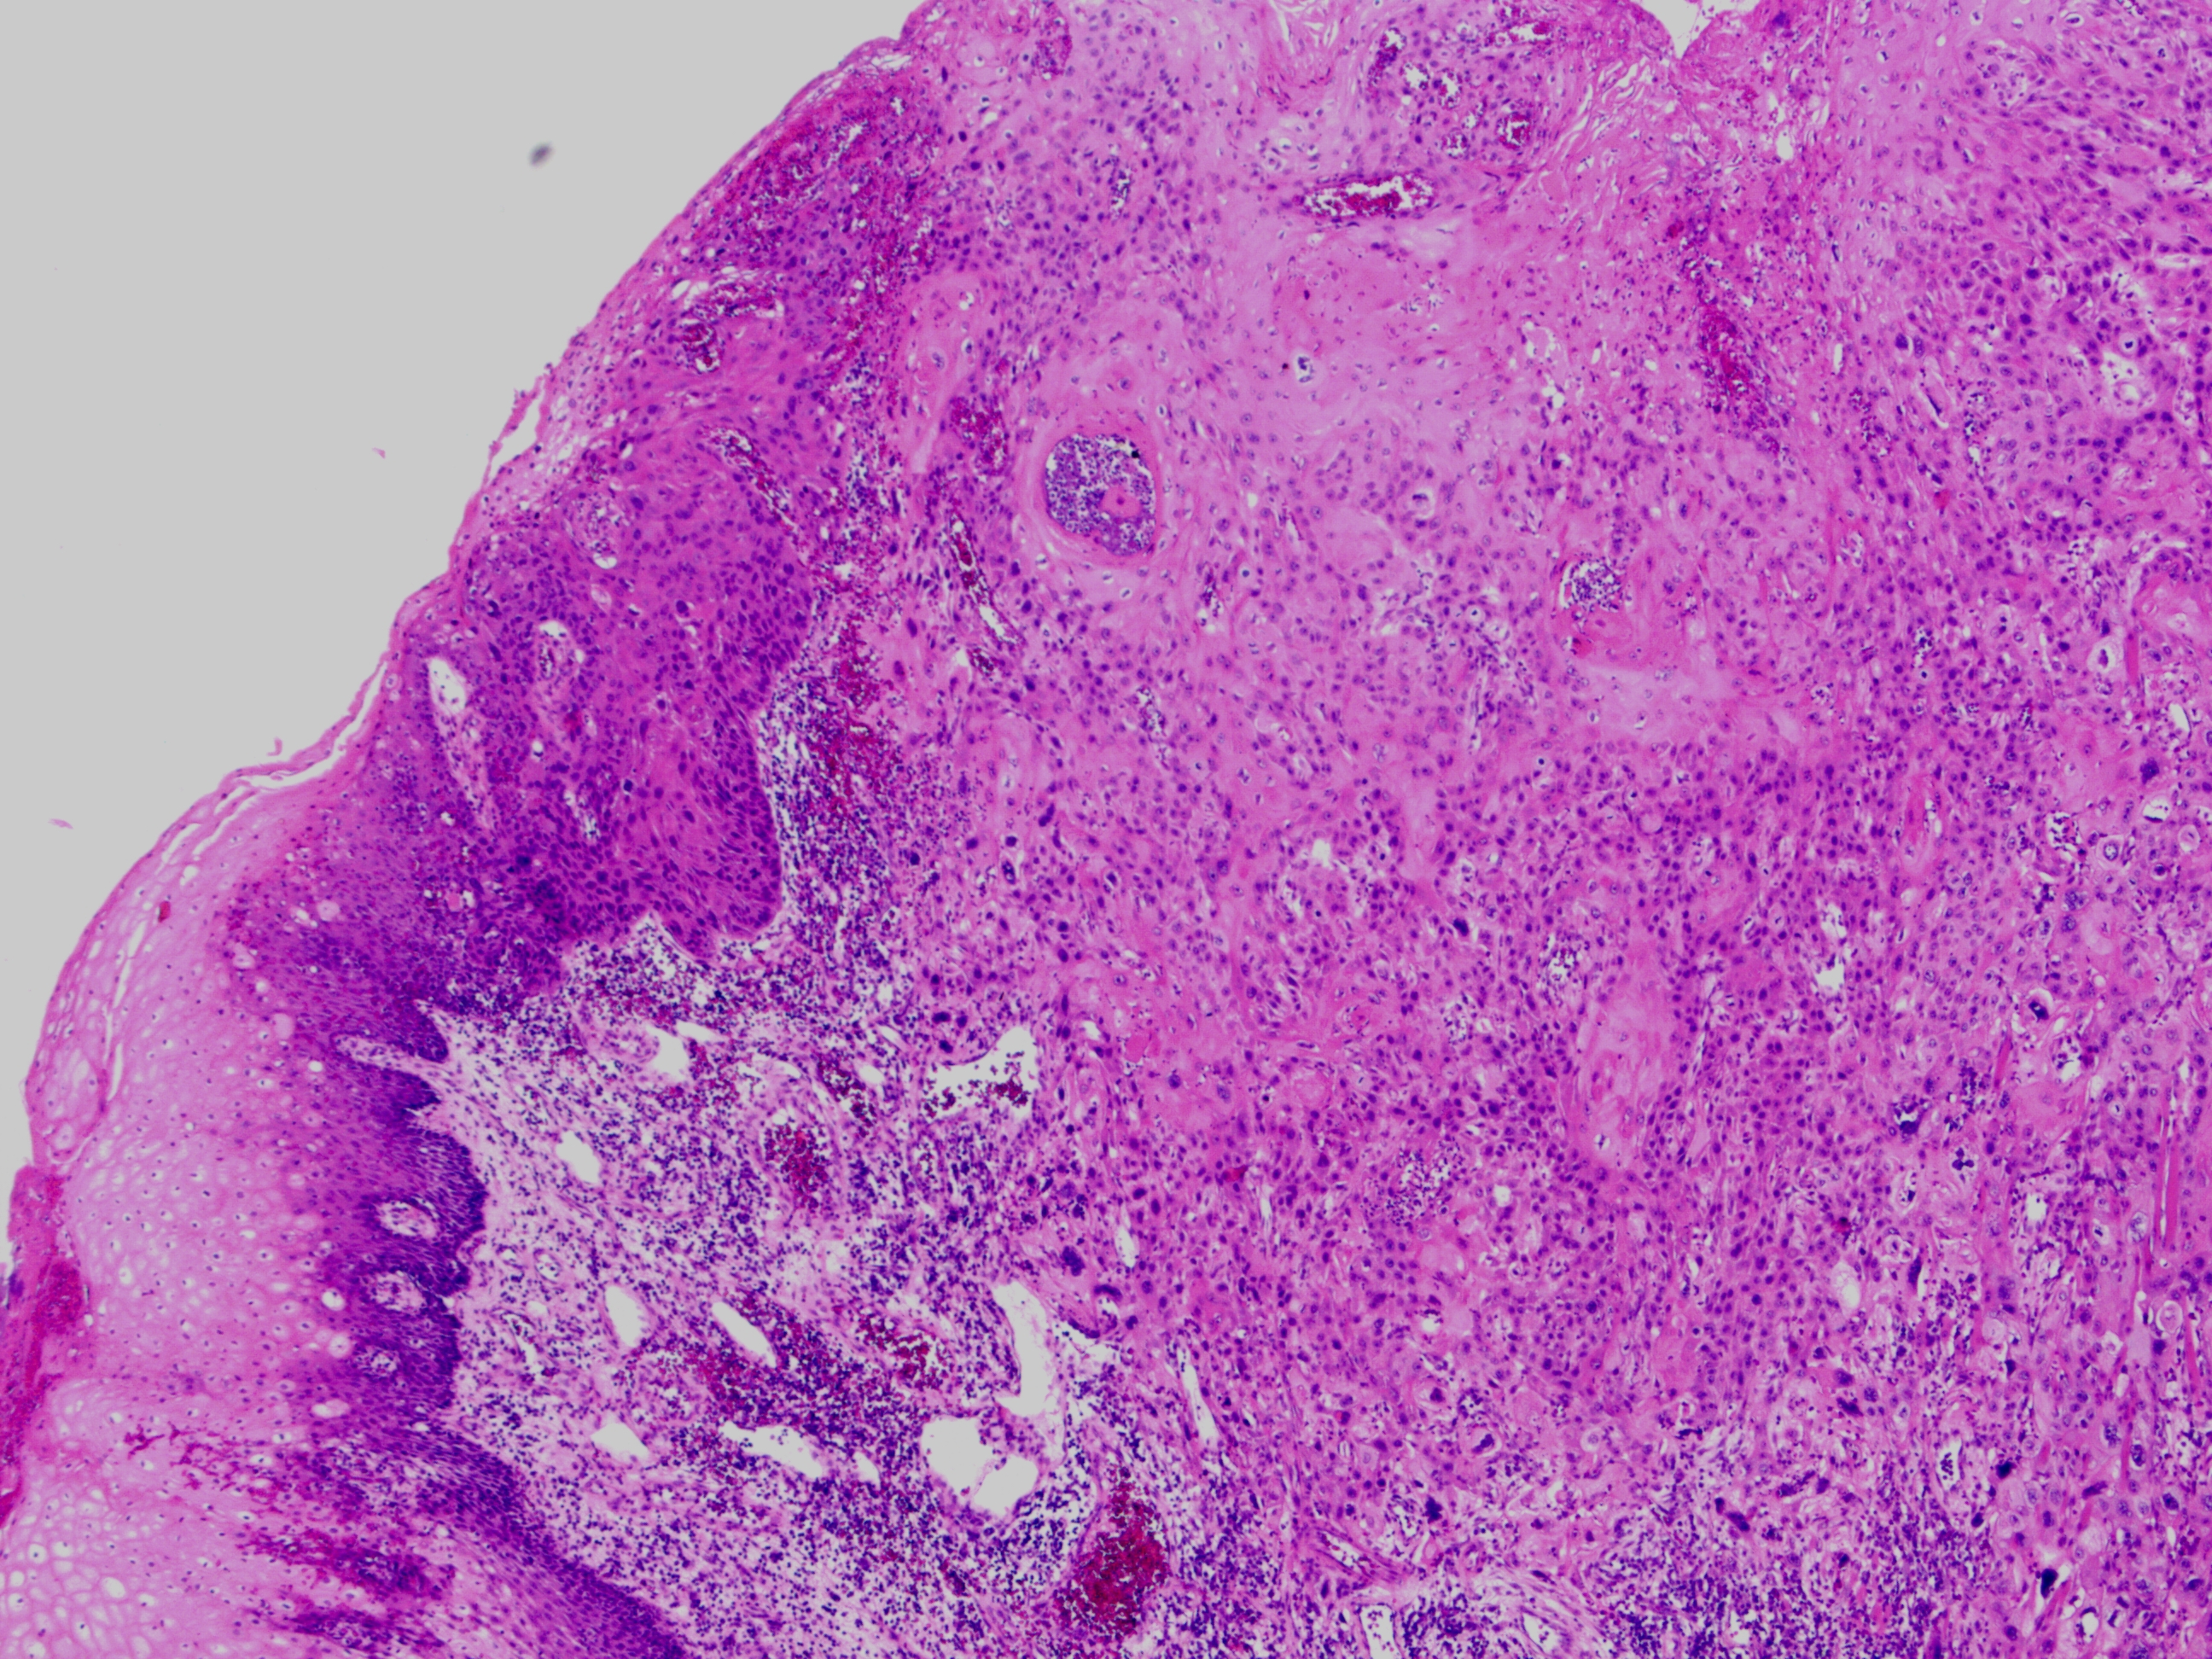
(H&E, 4x objective)
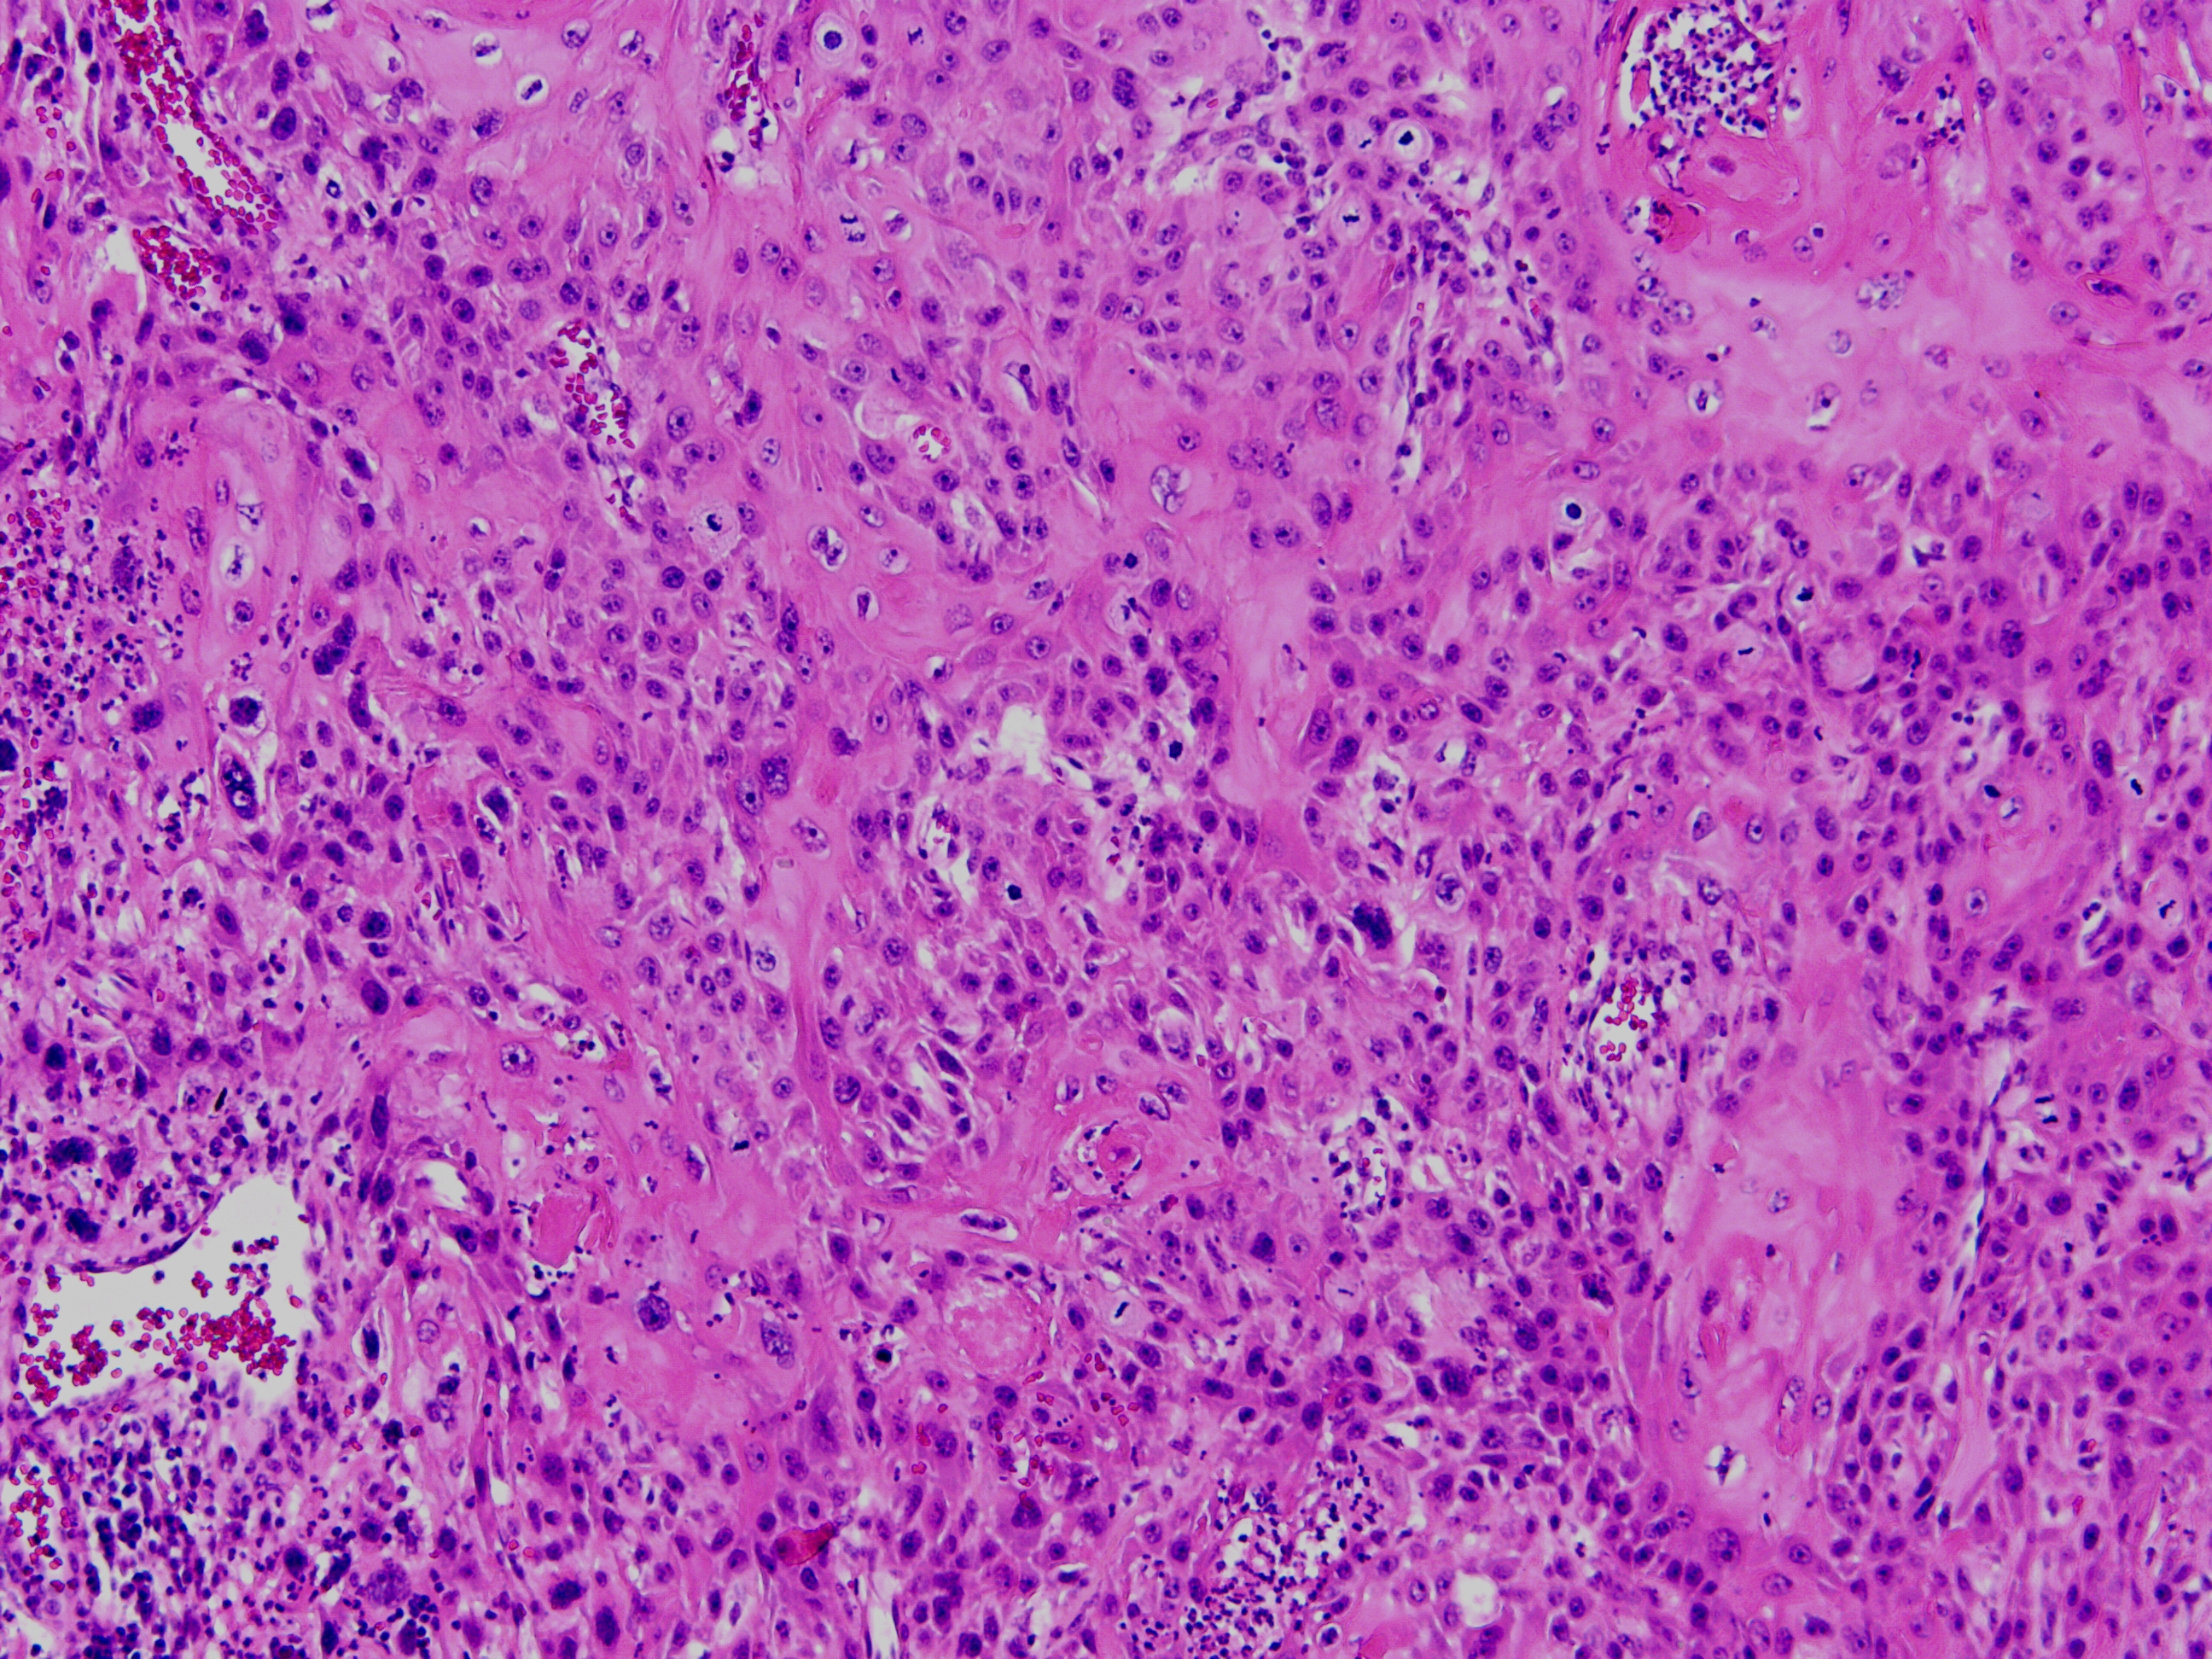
(H&E, 10x objective)
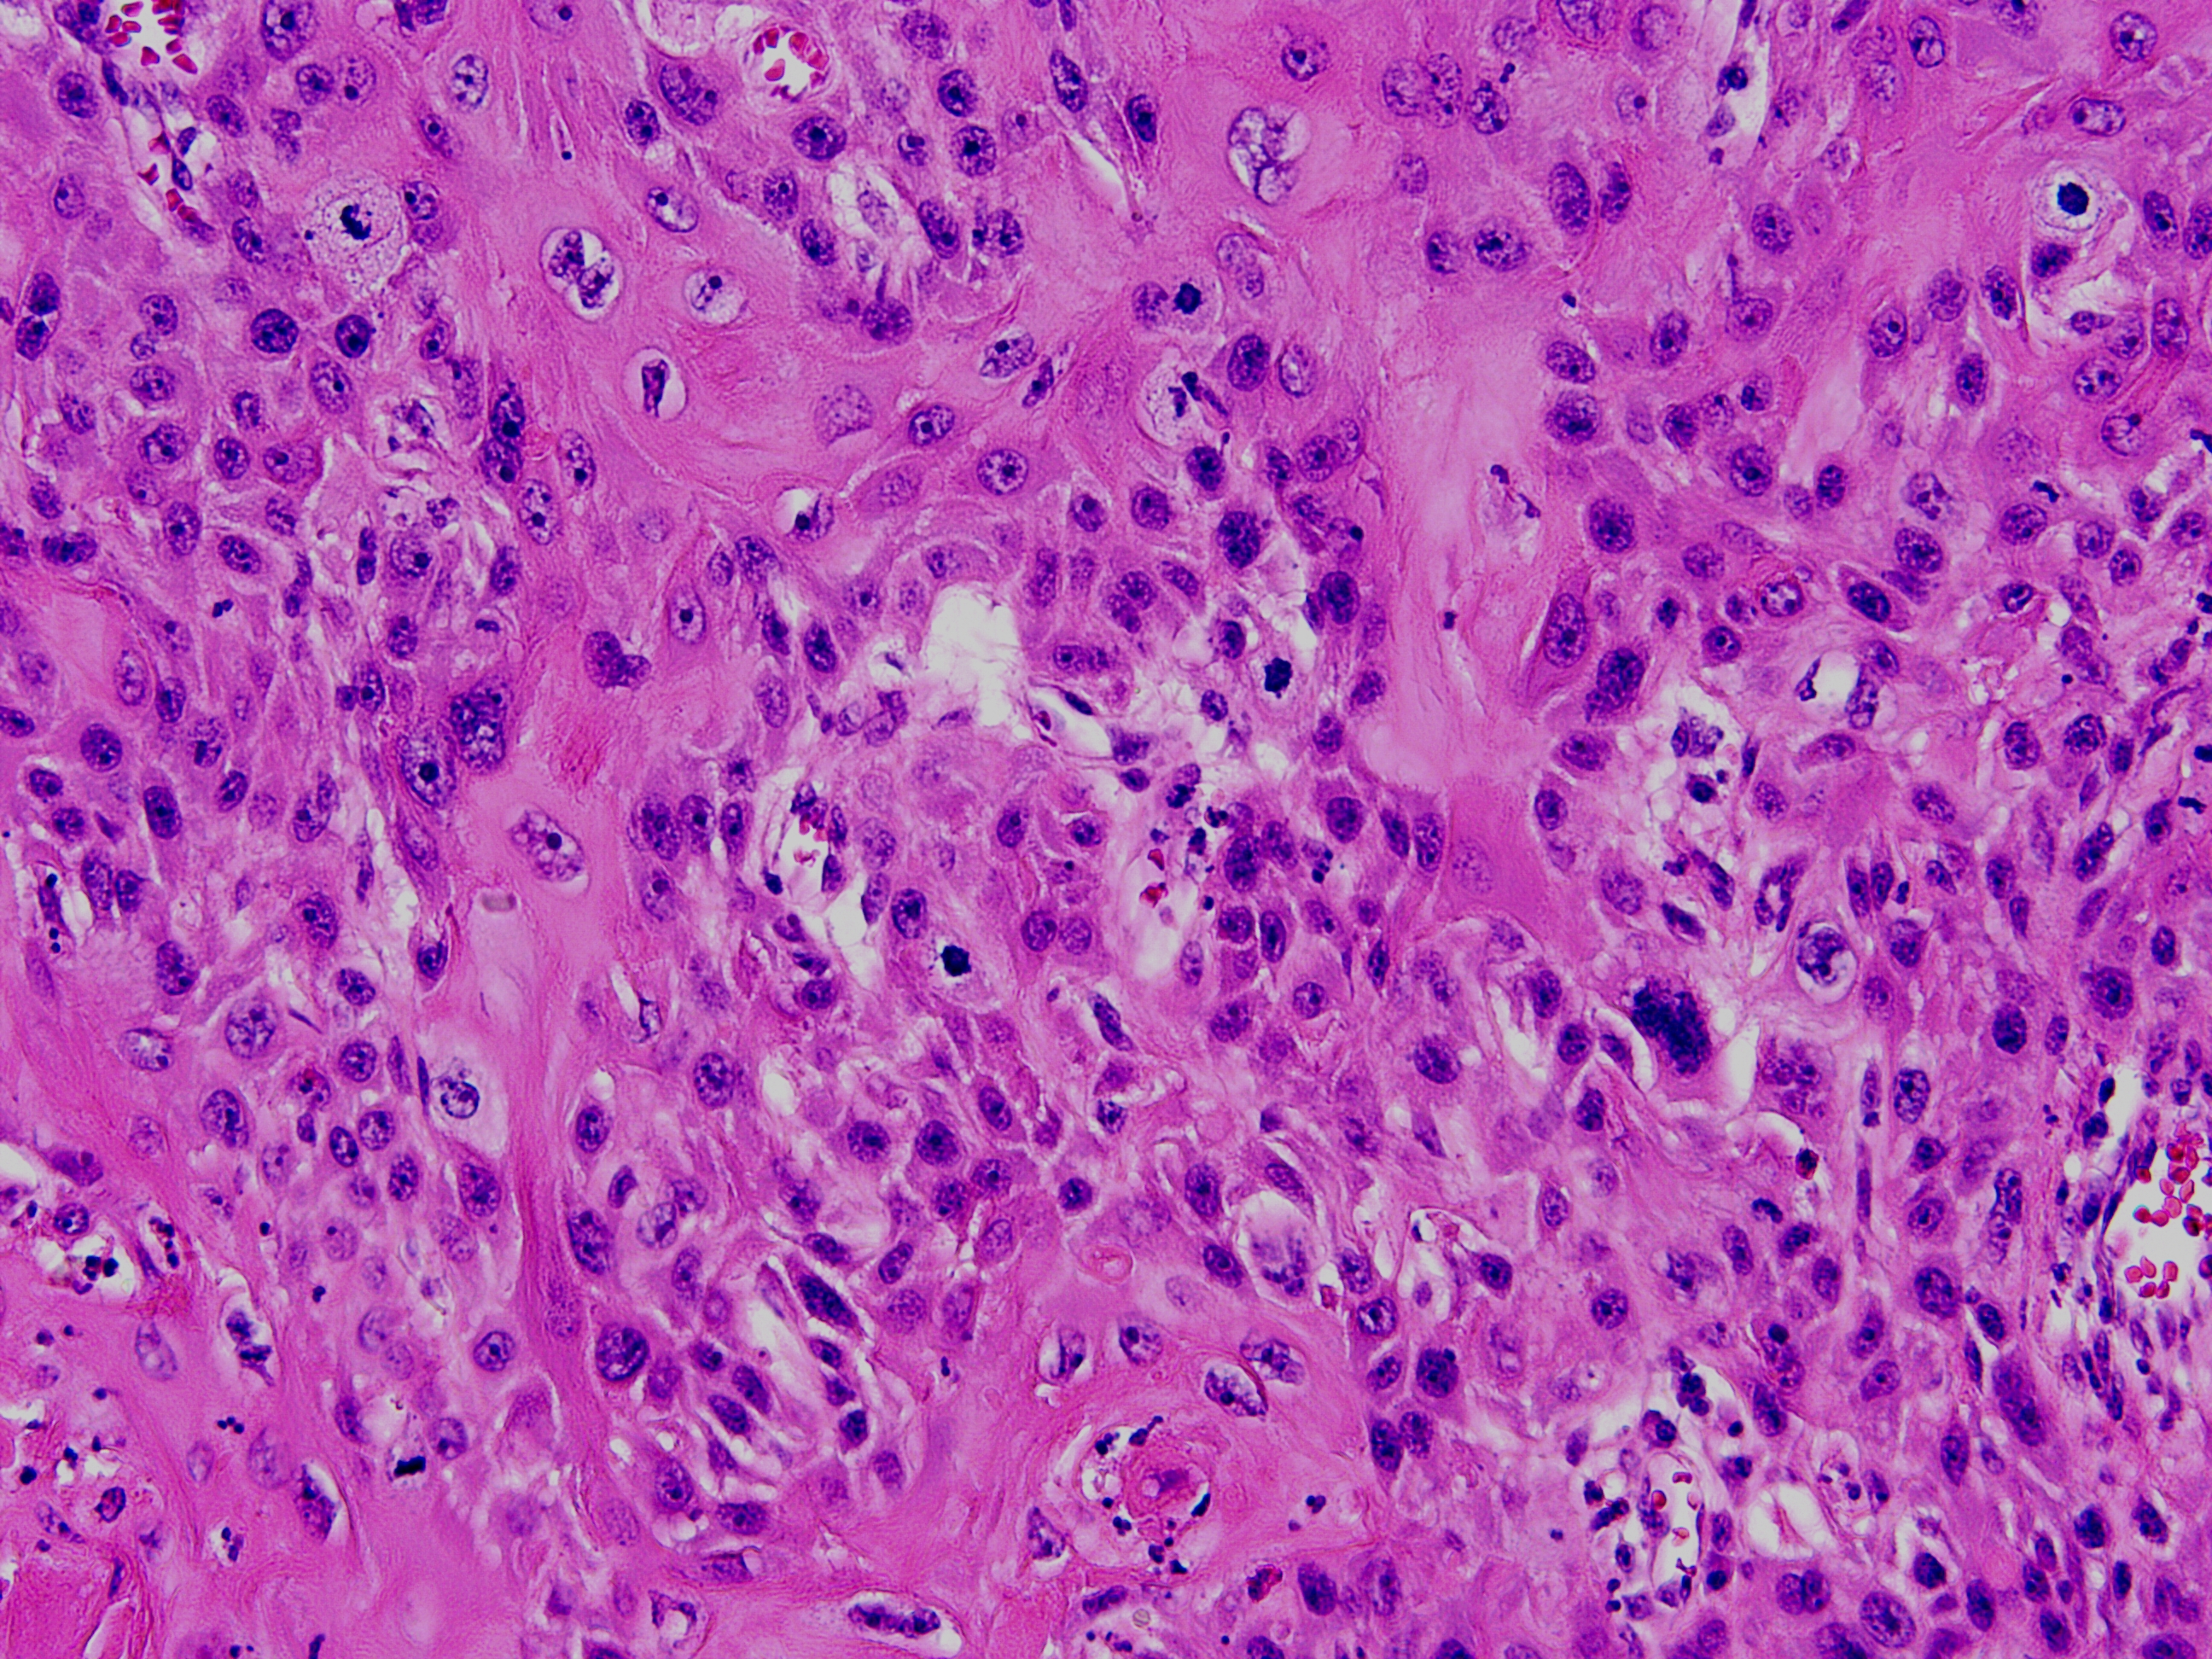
(H&E, 20x objective)
Formalin-fixed, paraffin-embedded tissue from the tongue, stained with H&E; three microscope photos from the lesion.
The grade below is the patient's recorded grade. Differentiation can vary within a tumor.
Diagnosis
Moderately differentiated squamous cell carcinoma (G2).